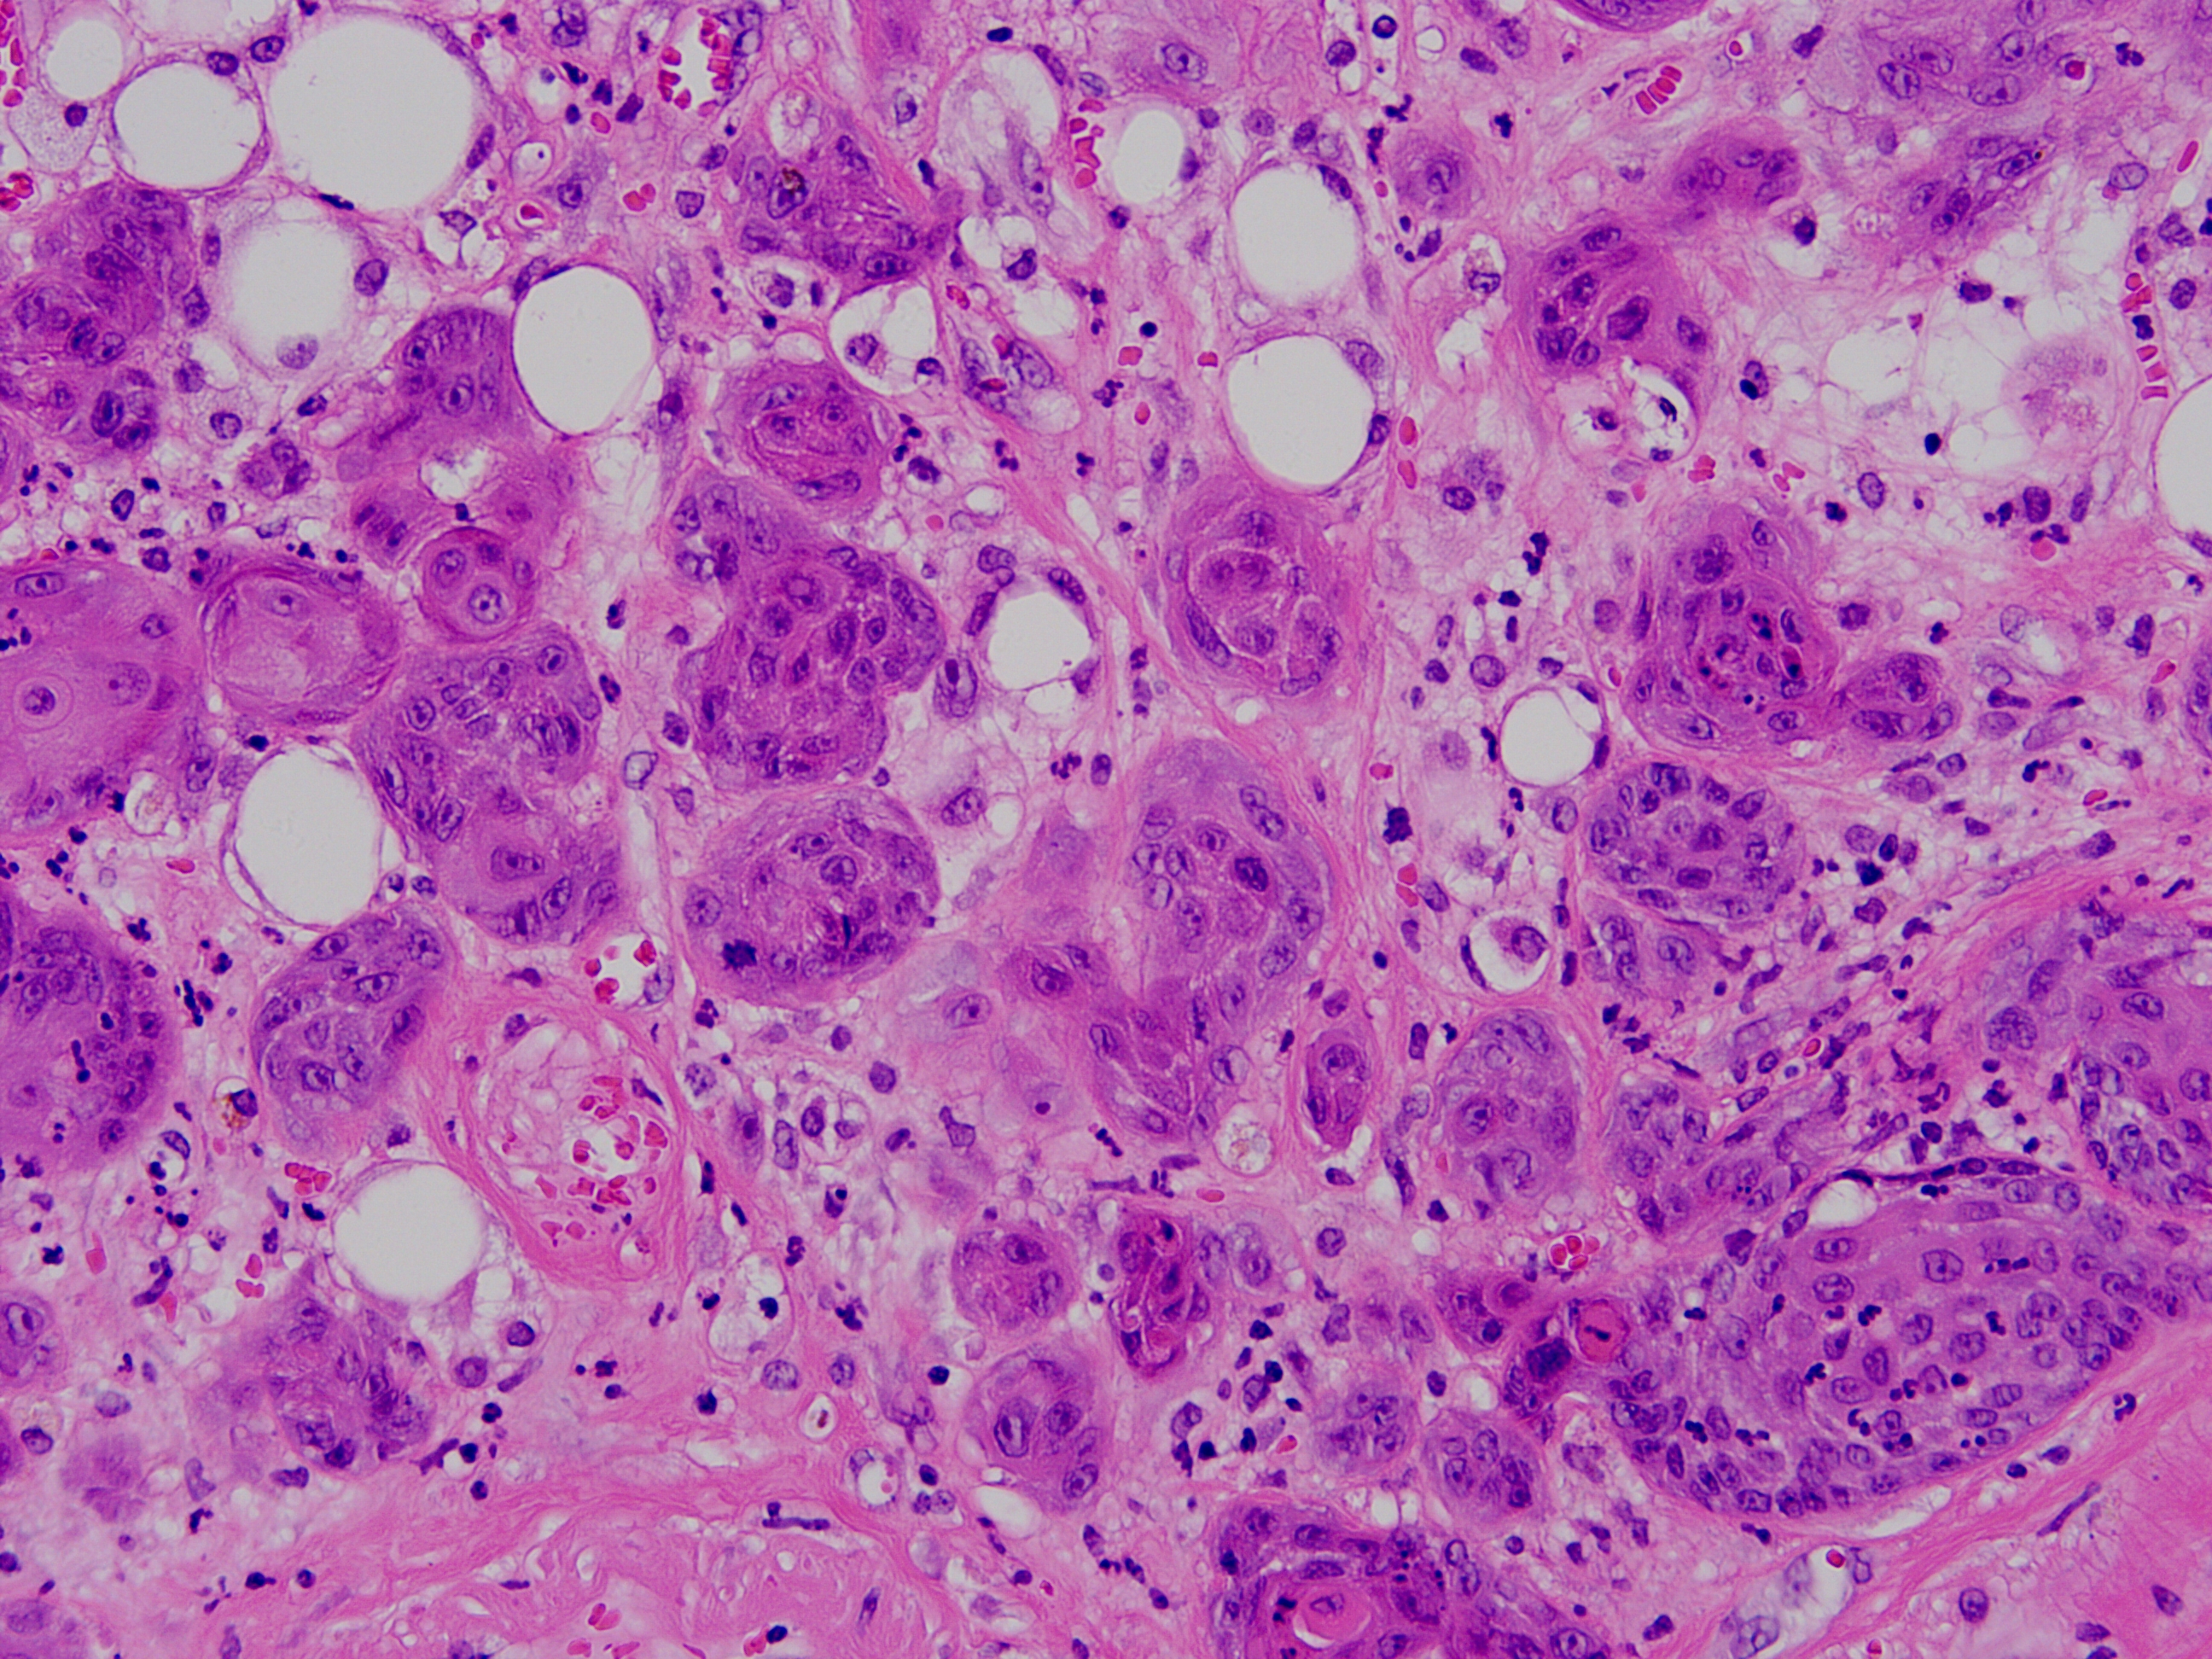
View 1: ×200.
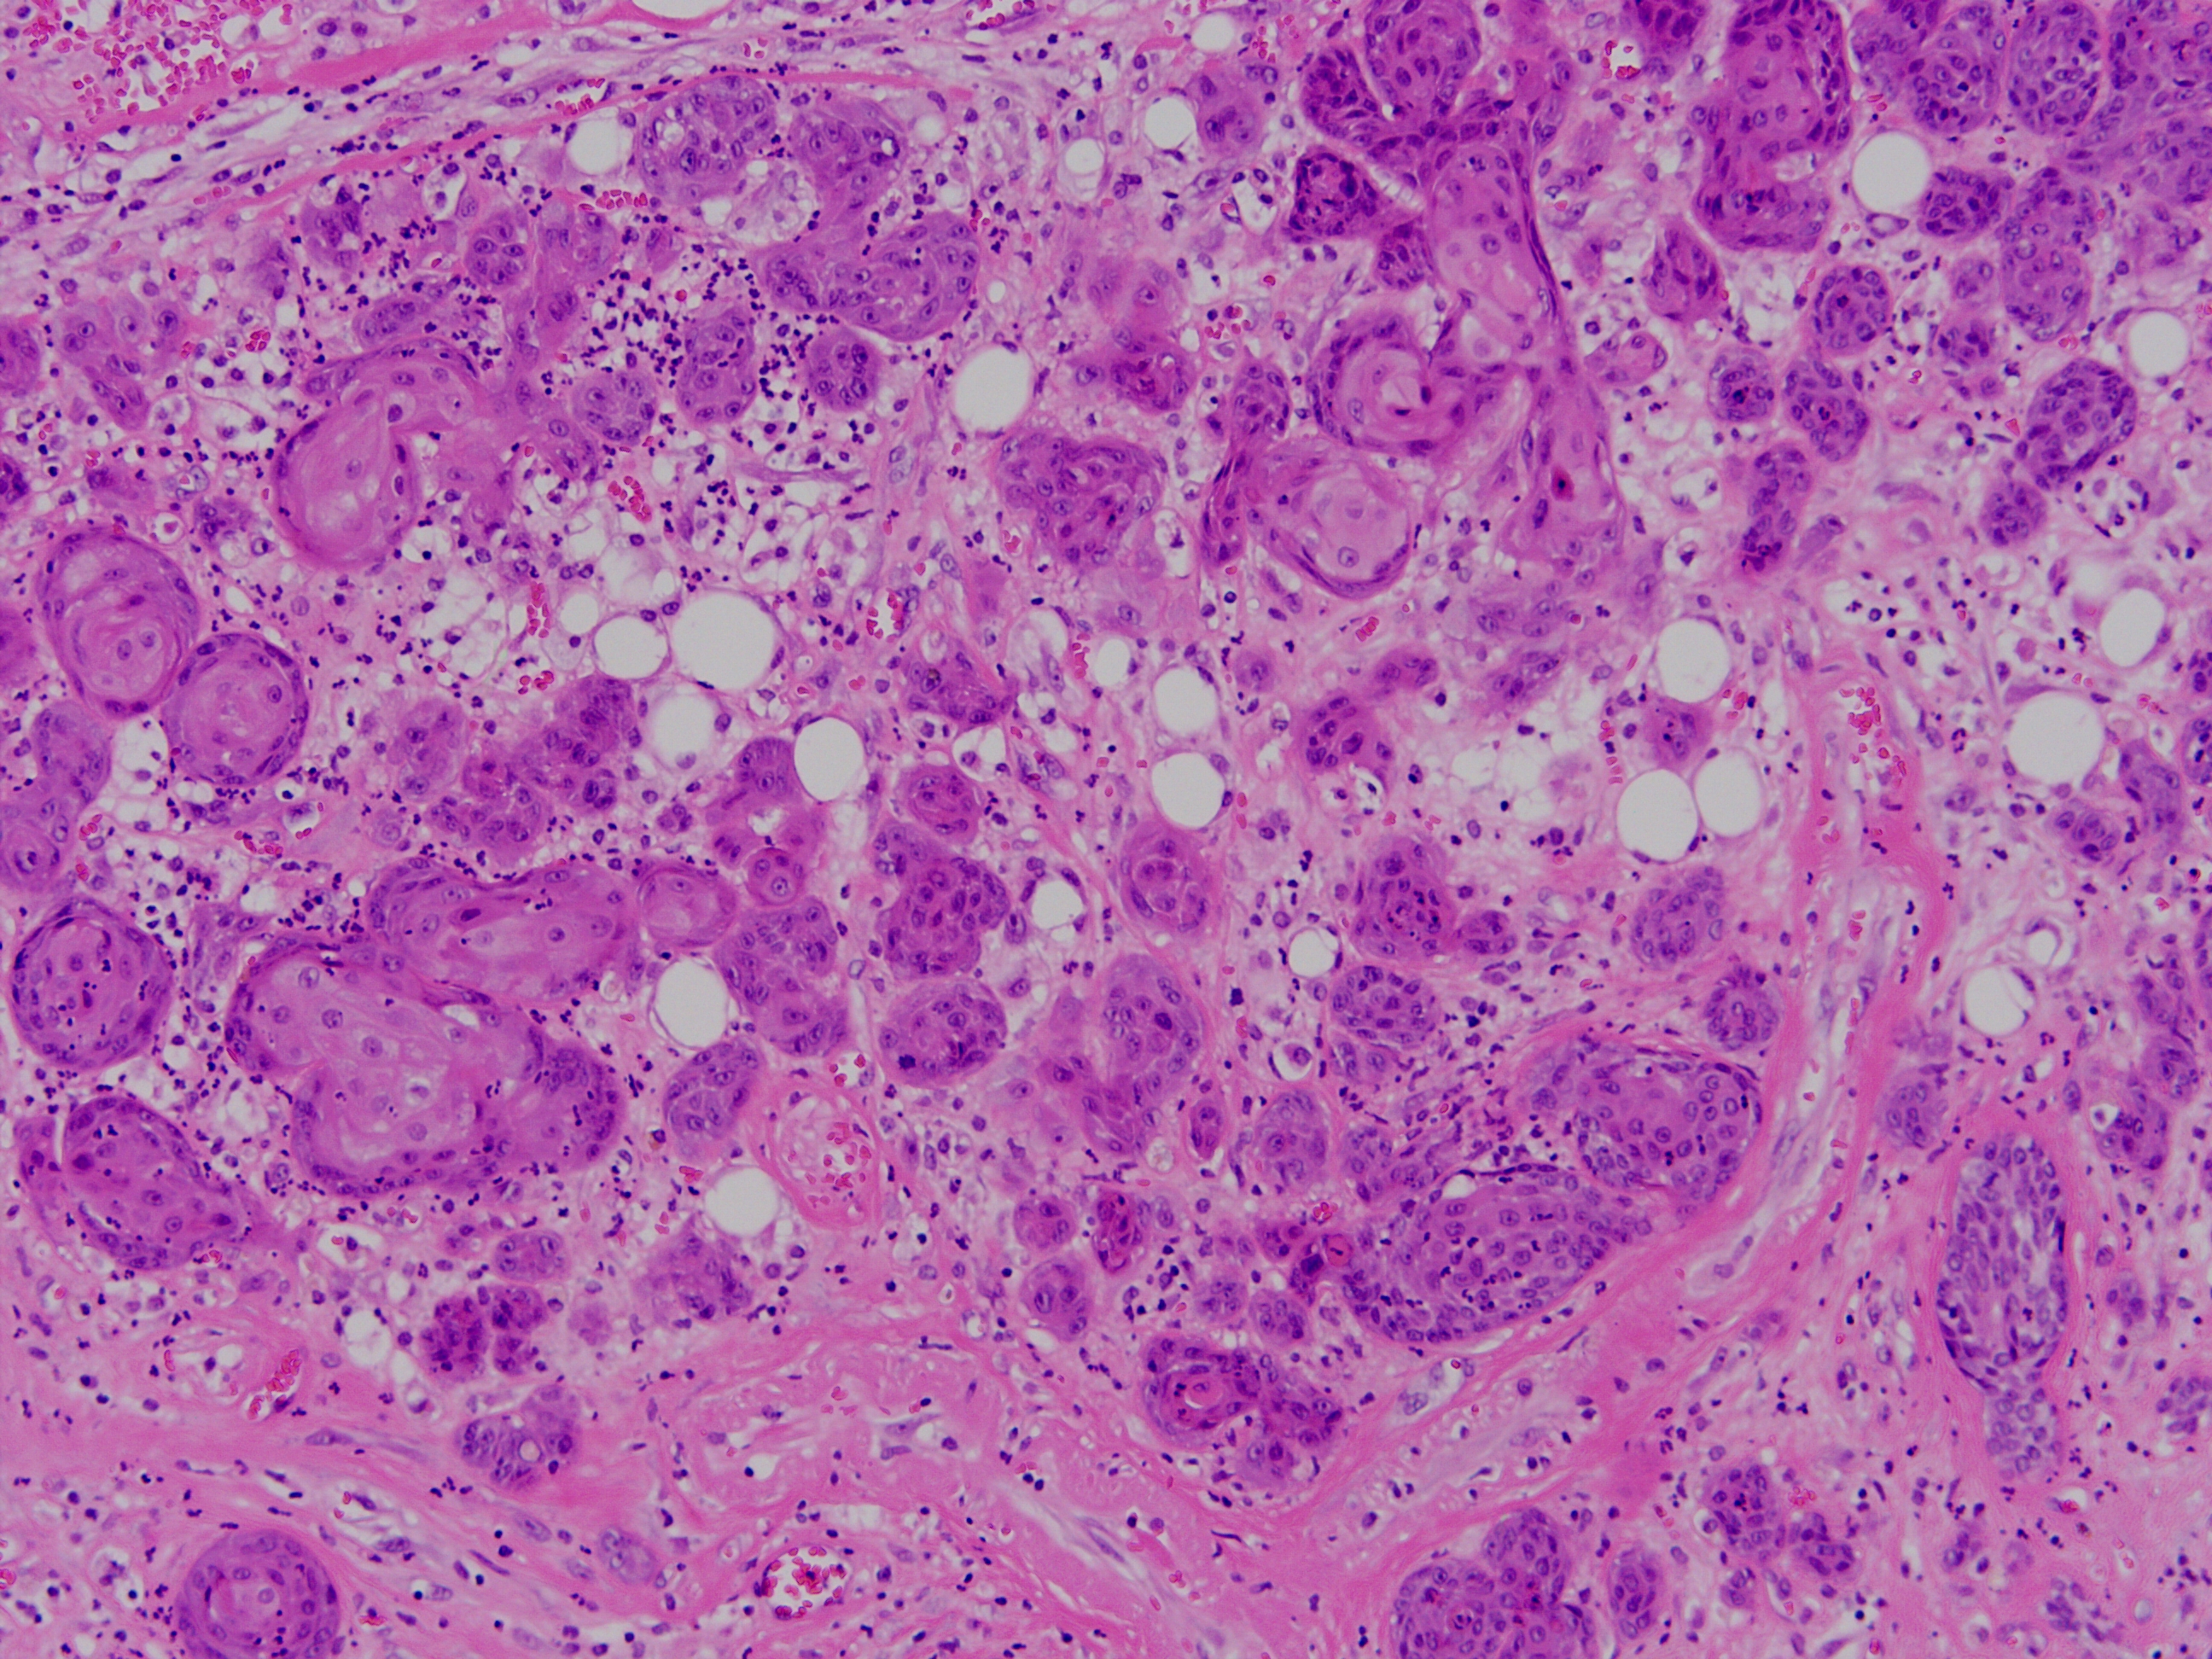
View 2: ×100.
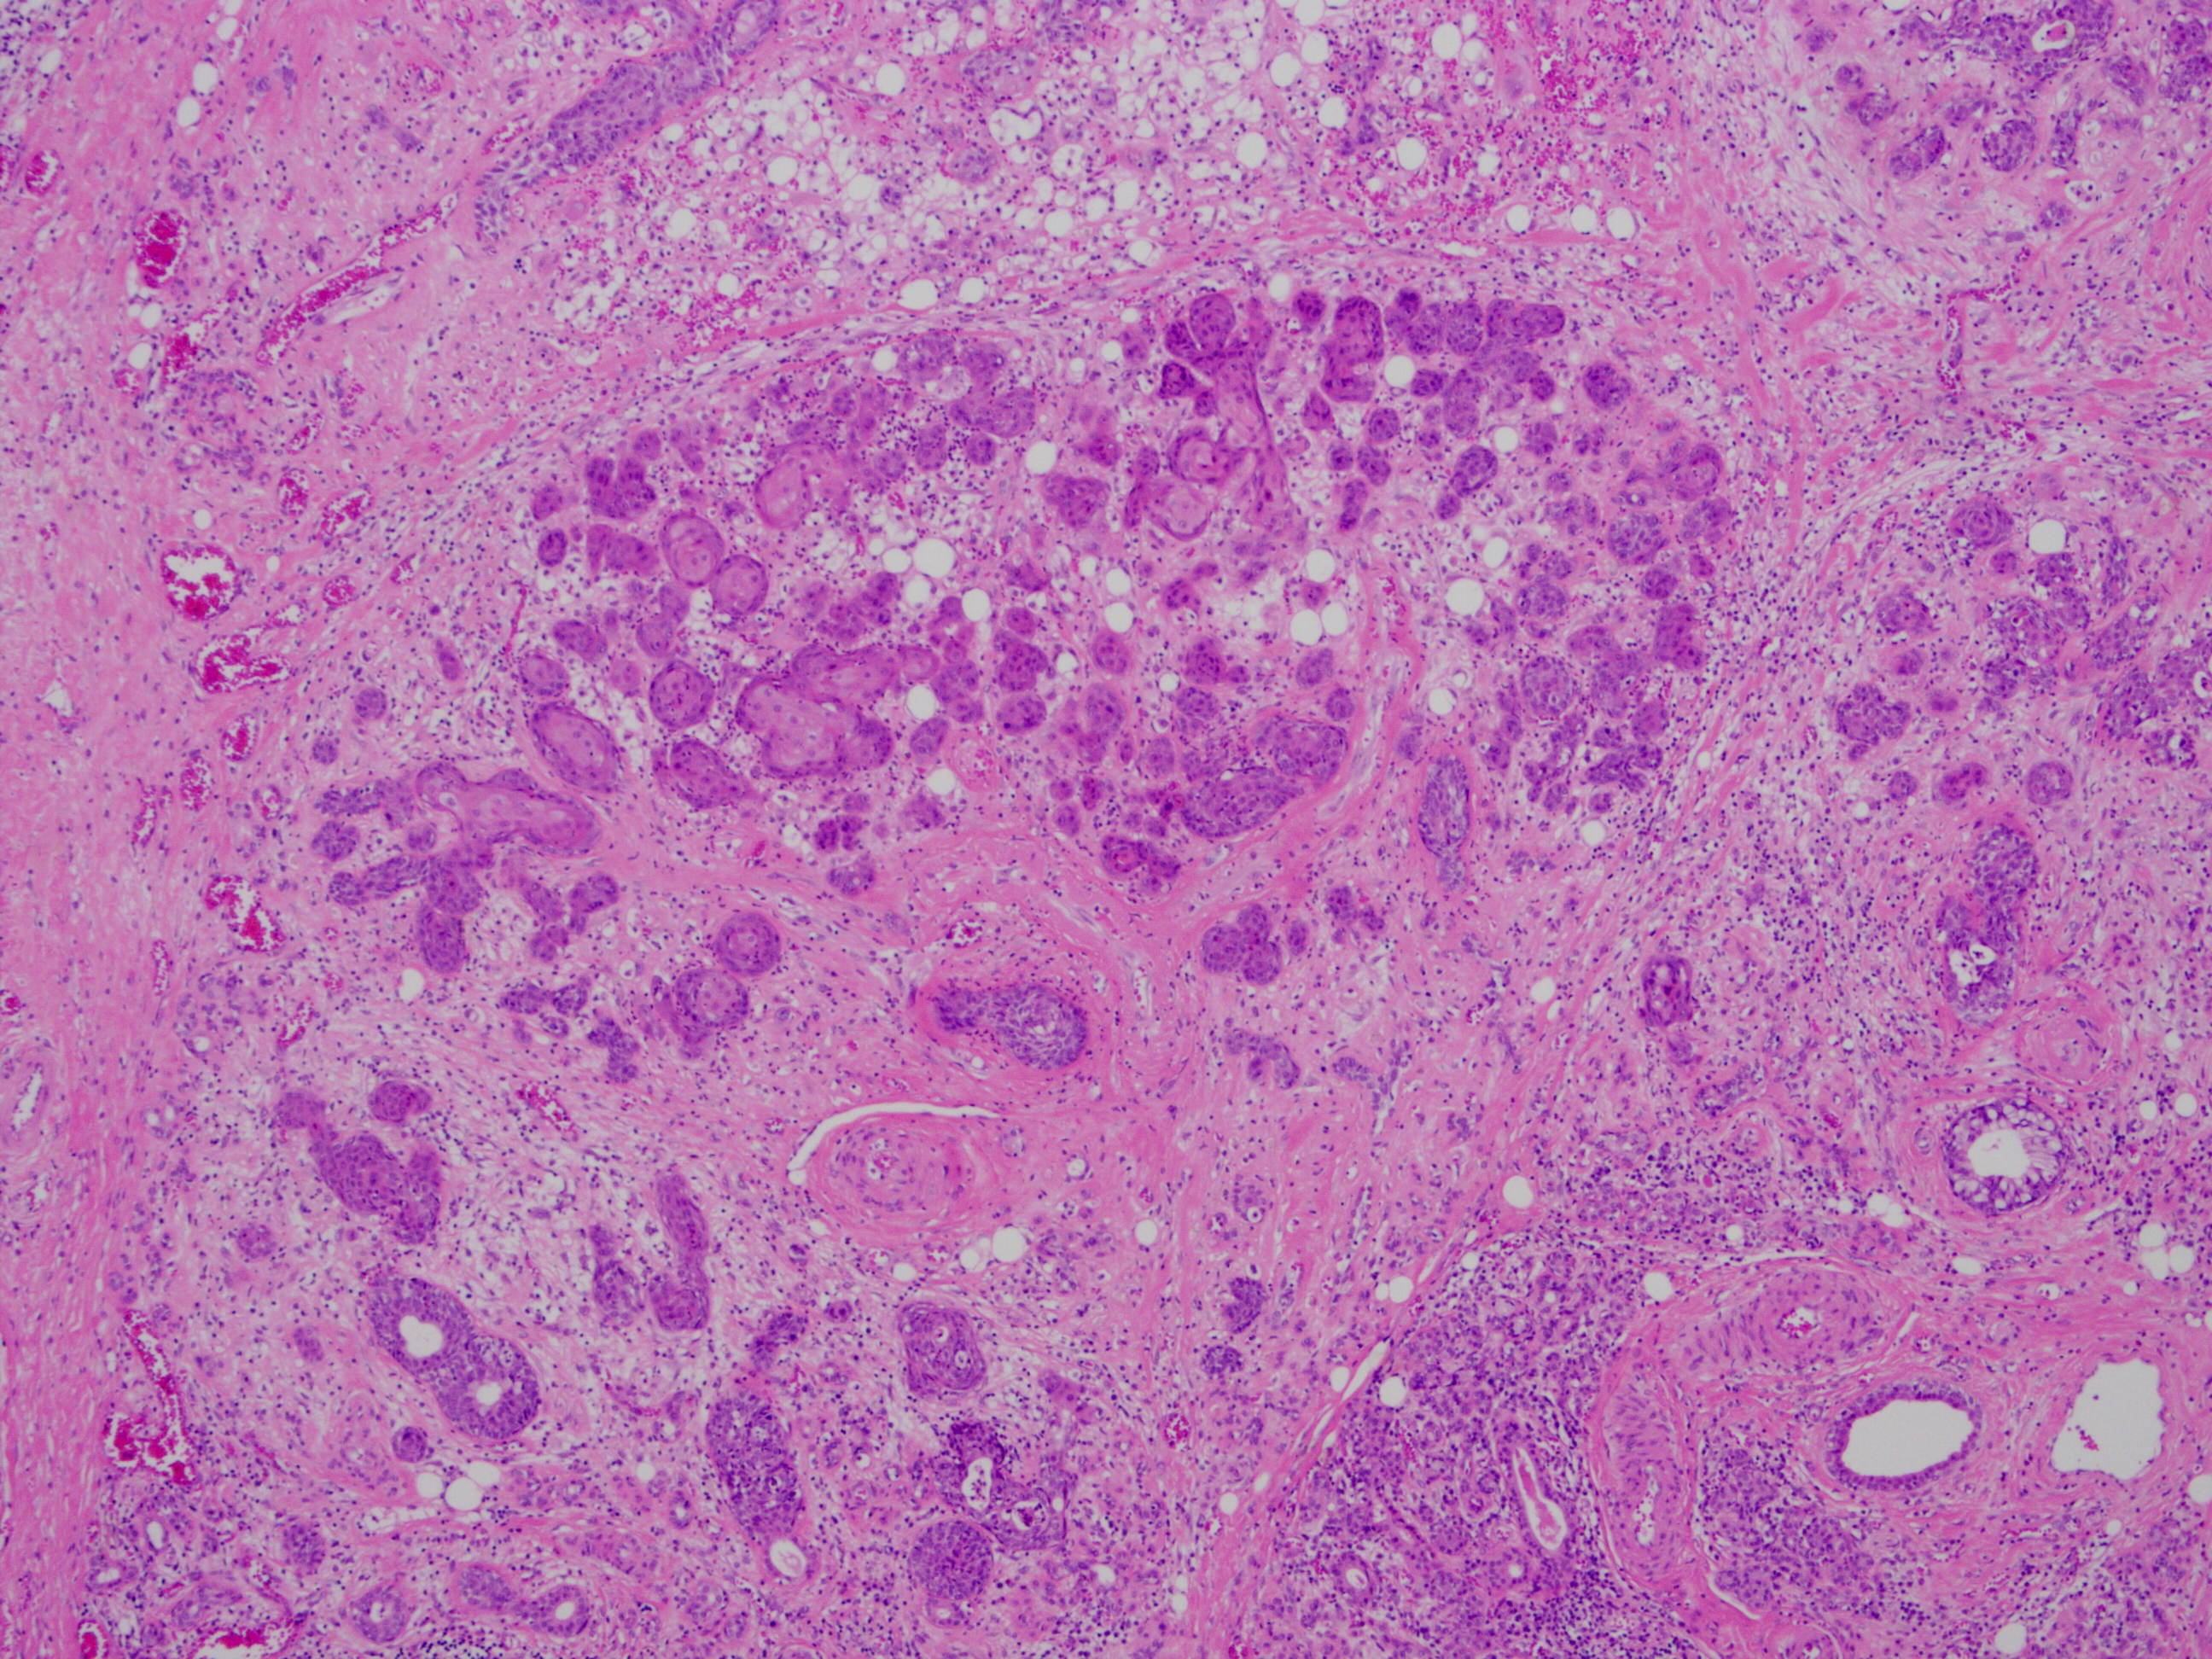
View 3: ×40.
Three views of one area: a lesion removed from the gingiva or jaw, stained with H&E, showing the center of the lesion.
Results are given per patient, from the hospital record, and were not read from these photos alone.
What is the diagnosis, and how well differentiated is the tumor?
Squamous cell carcinoma (SCC), well differentiated.
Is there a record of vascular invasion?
No.
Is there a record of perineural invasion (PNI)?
No, none was recorded.
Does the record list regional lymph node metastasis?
Yes.
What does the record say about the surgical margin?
Negative.